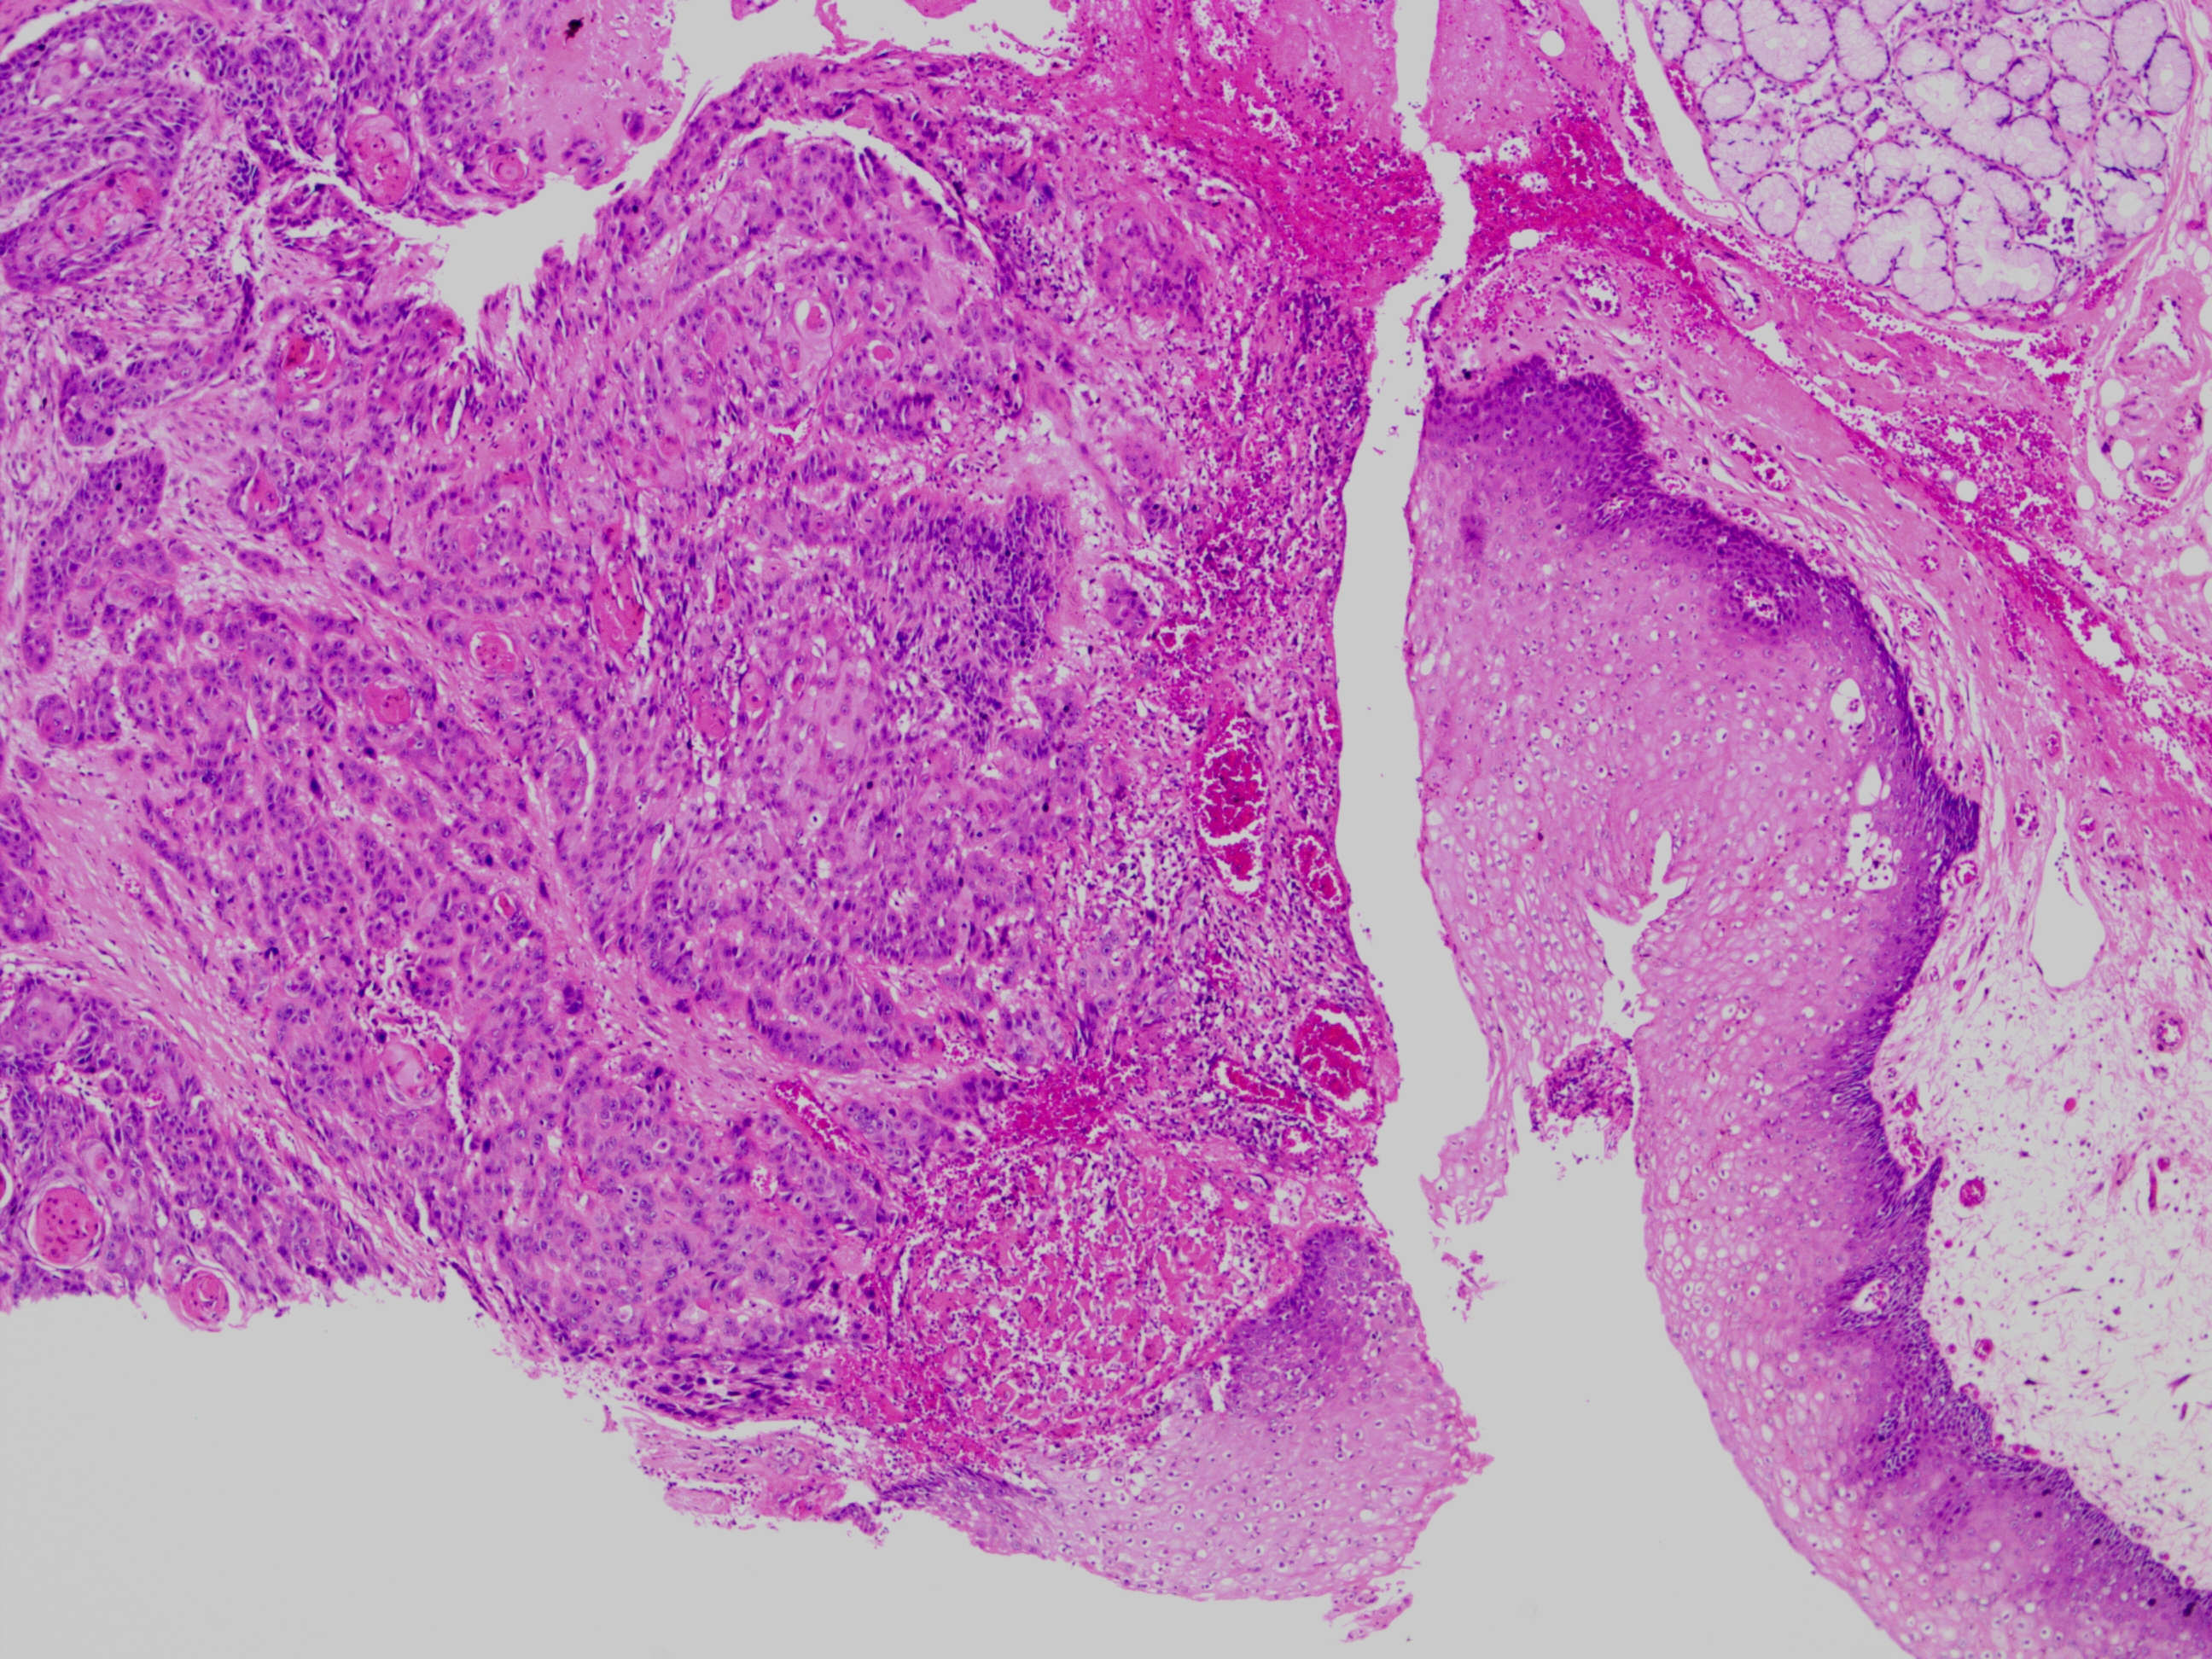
Above: total magnification 40×.
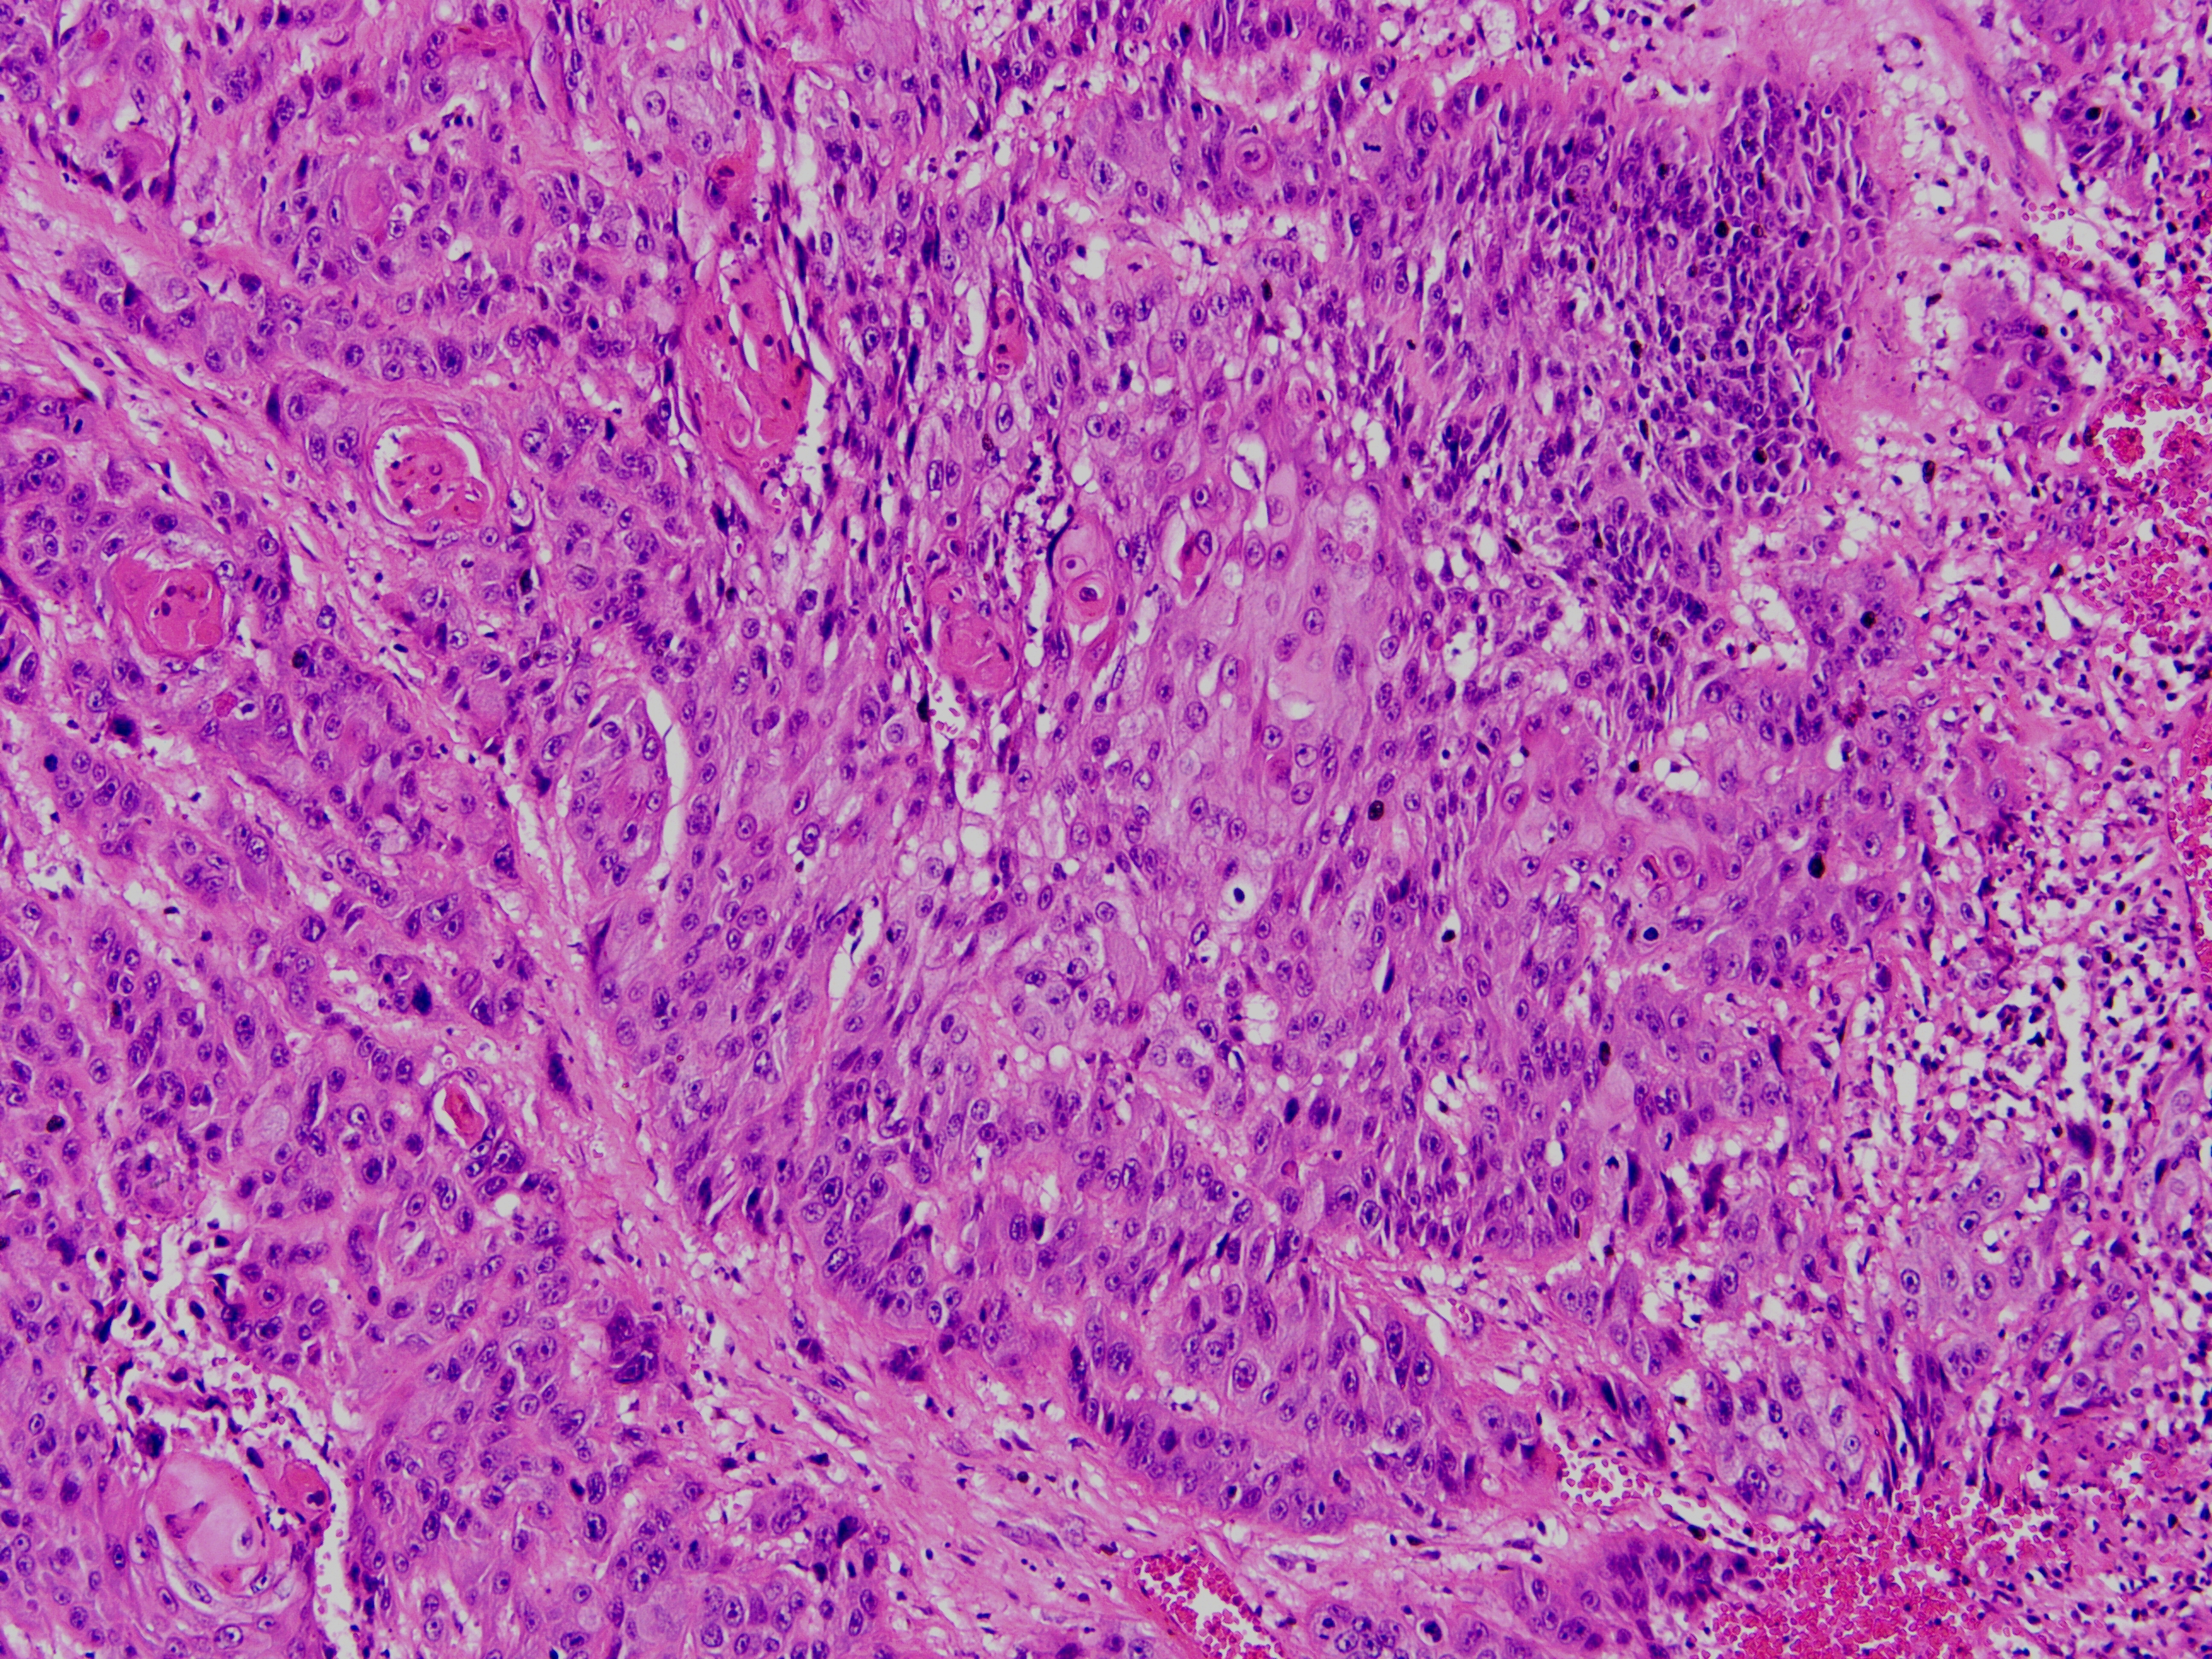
Above: total magnification 100×.
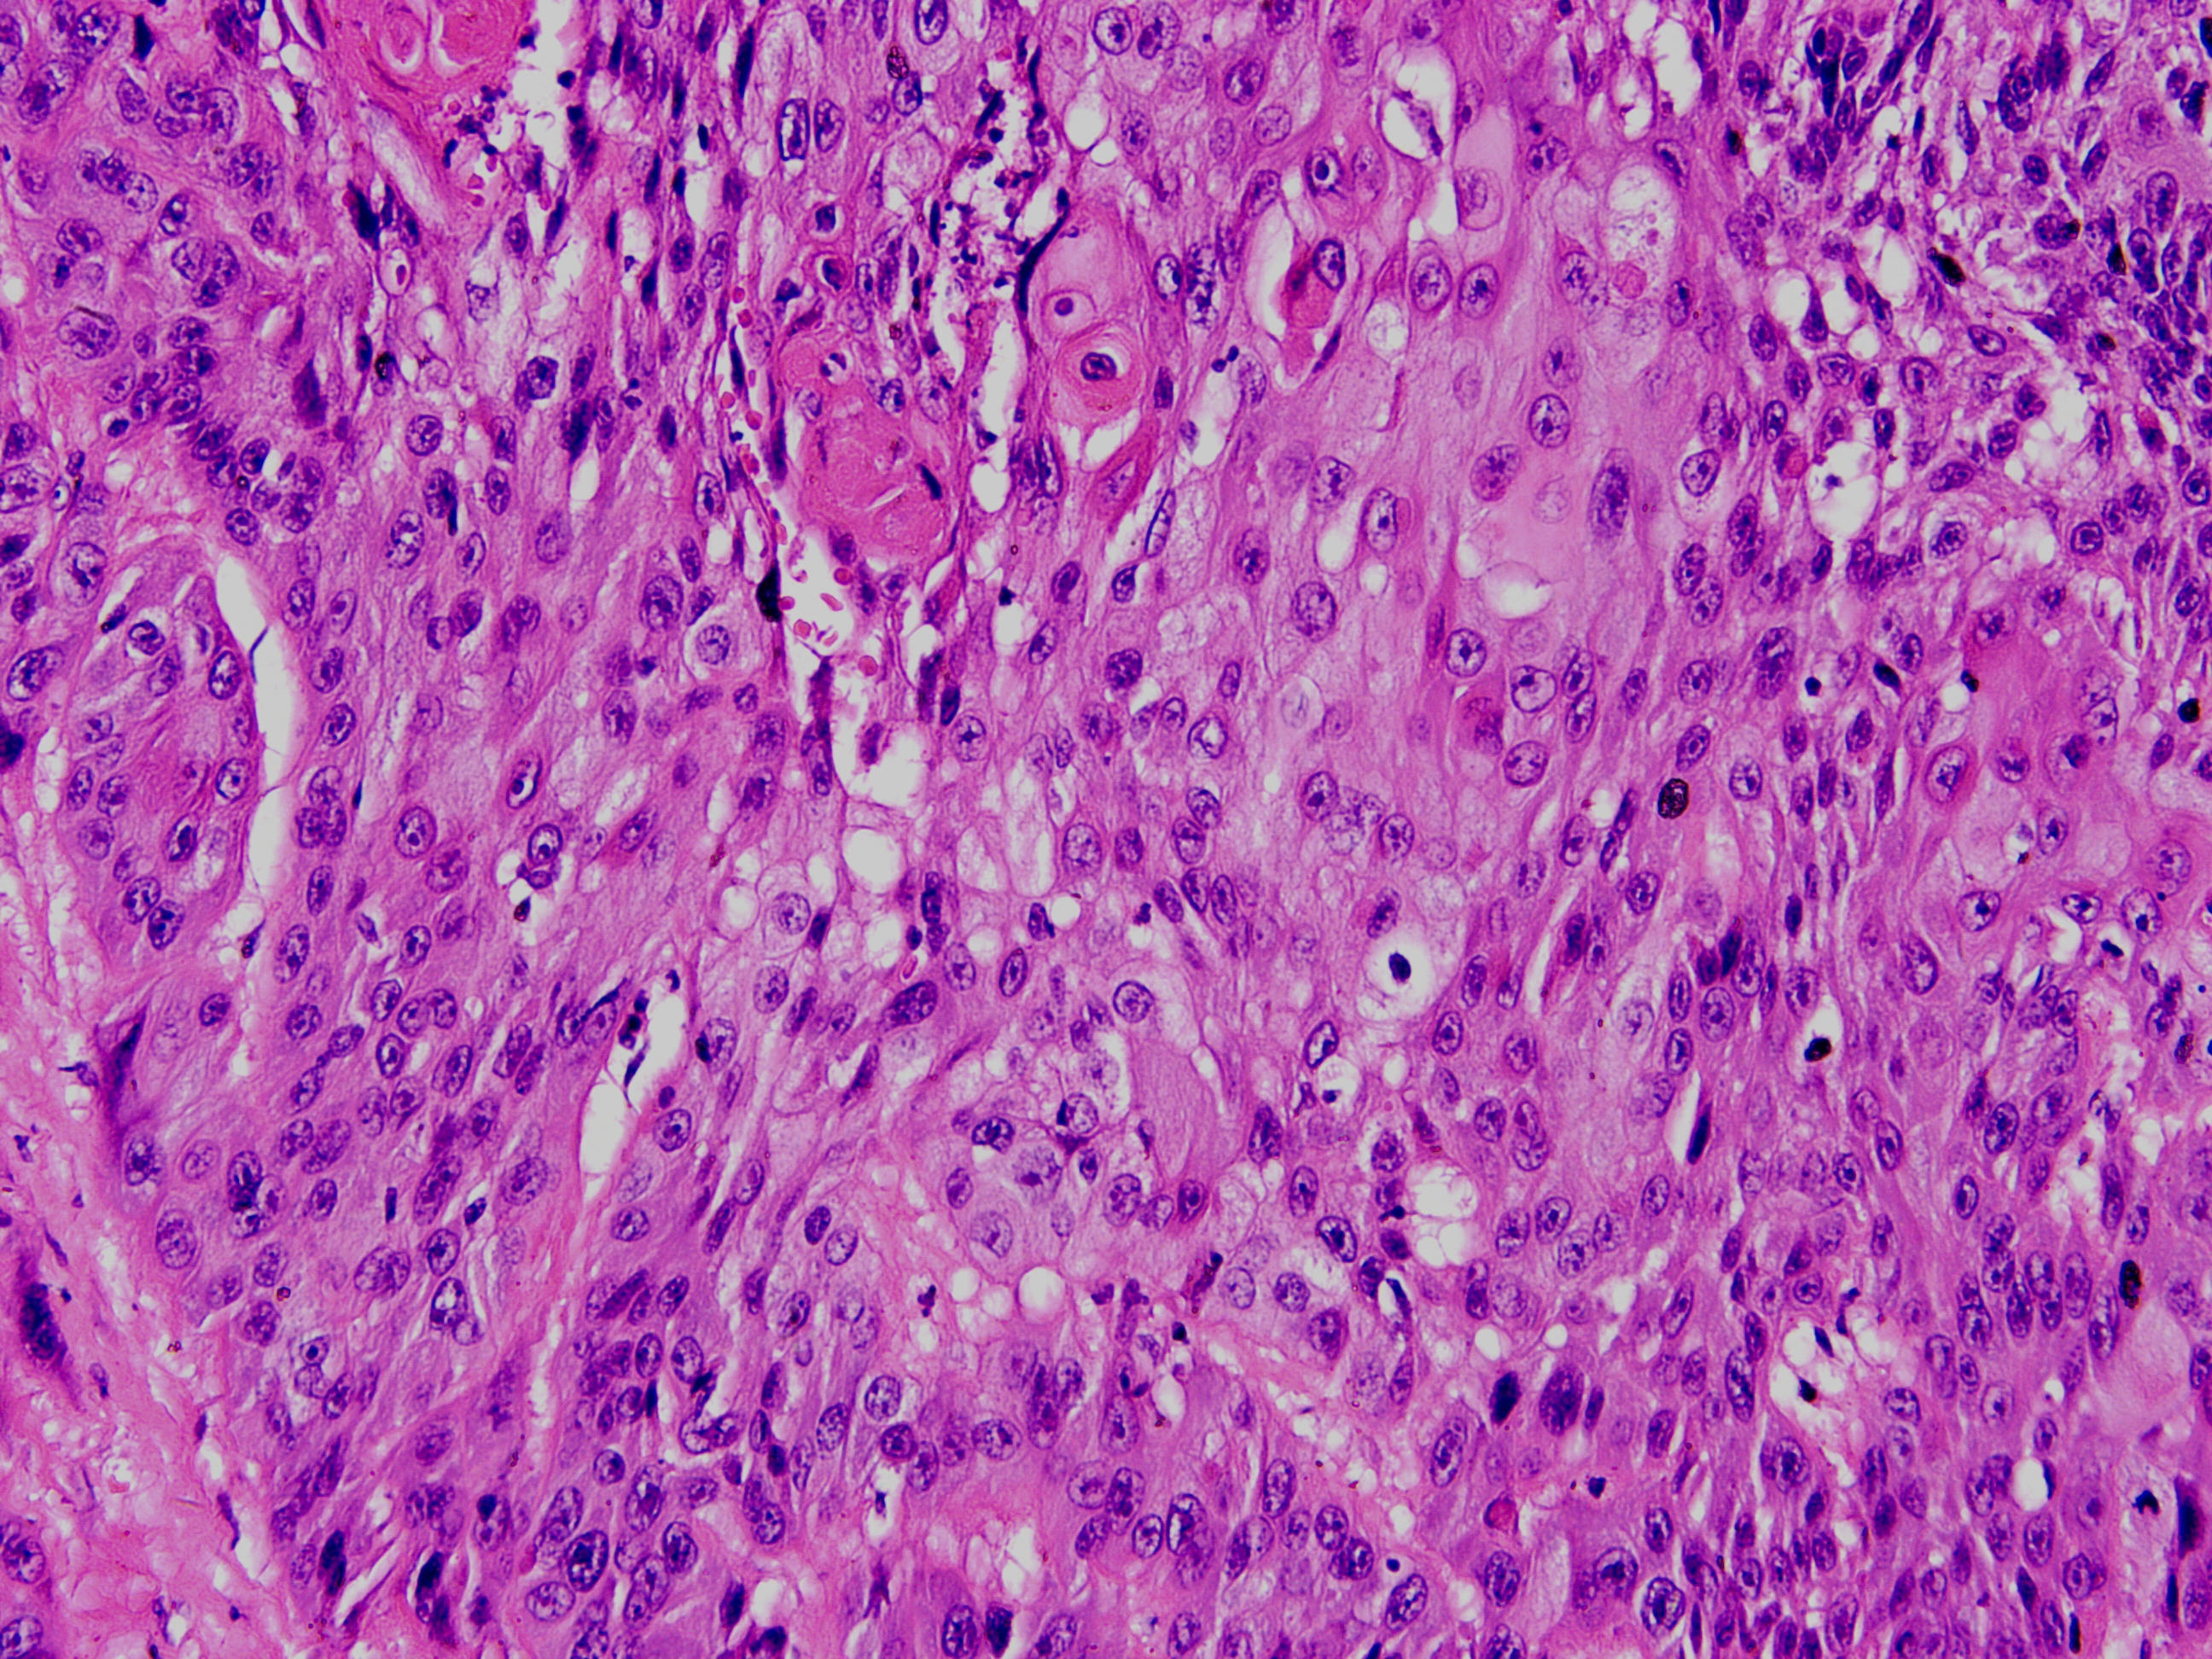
Above: total magnification 200×.
Paraffin section from the tongue, H&E: three microscope photos from the tumor.
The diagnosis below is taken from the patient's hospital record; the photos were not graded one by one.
Diagnosis: squamous cell carcinoma
Histologic grade: moderately differentiated